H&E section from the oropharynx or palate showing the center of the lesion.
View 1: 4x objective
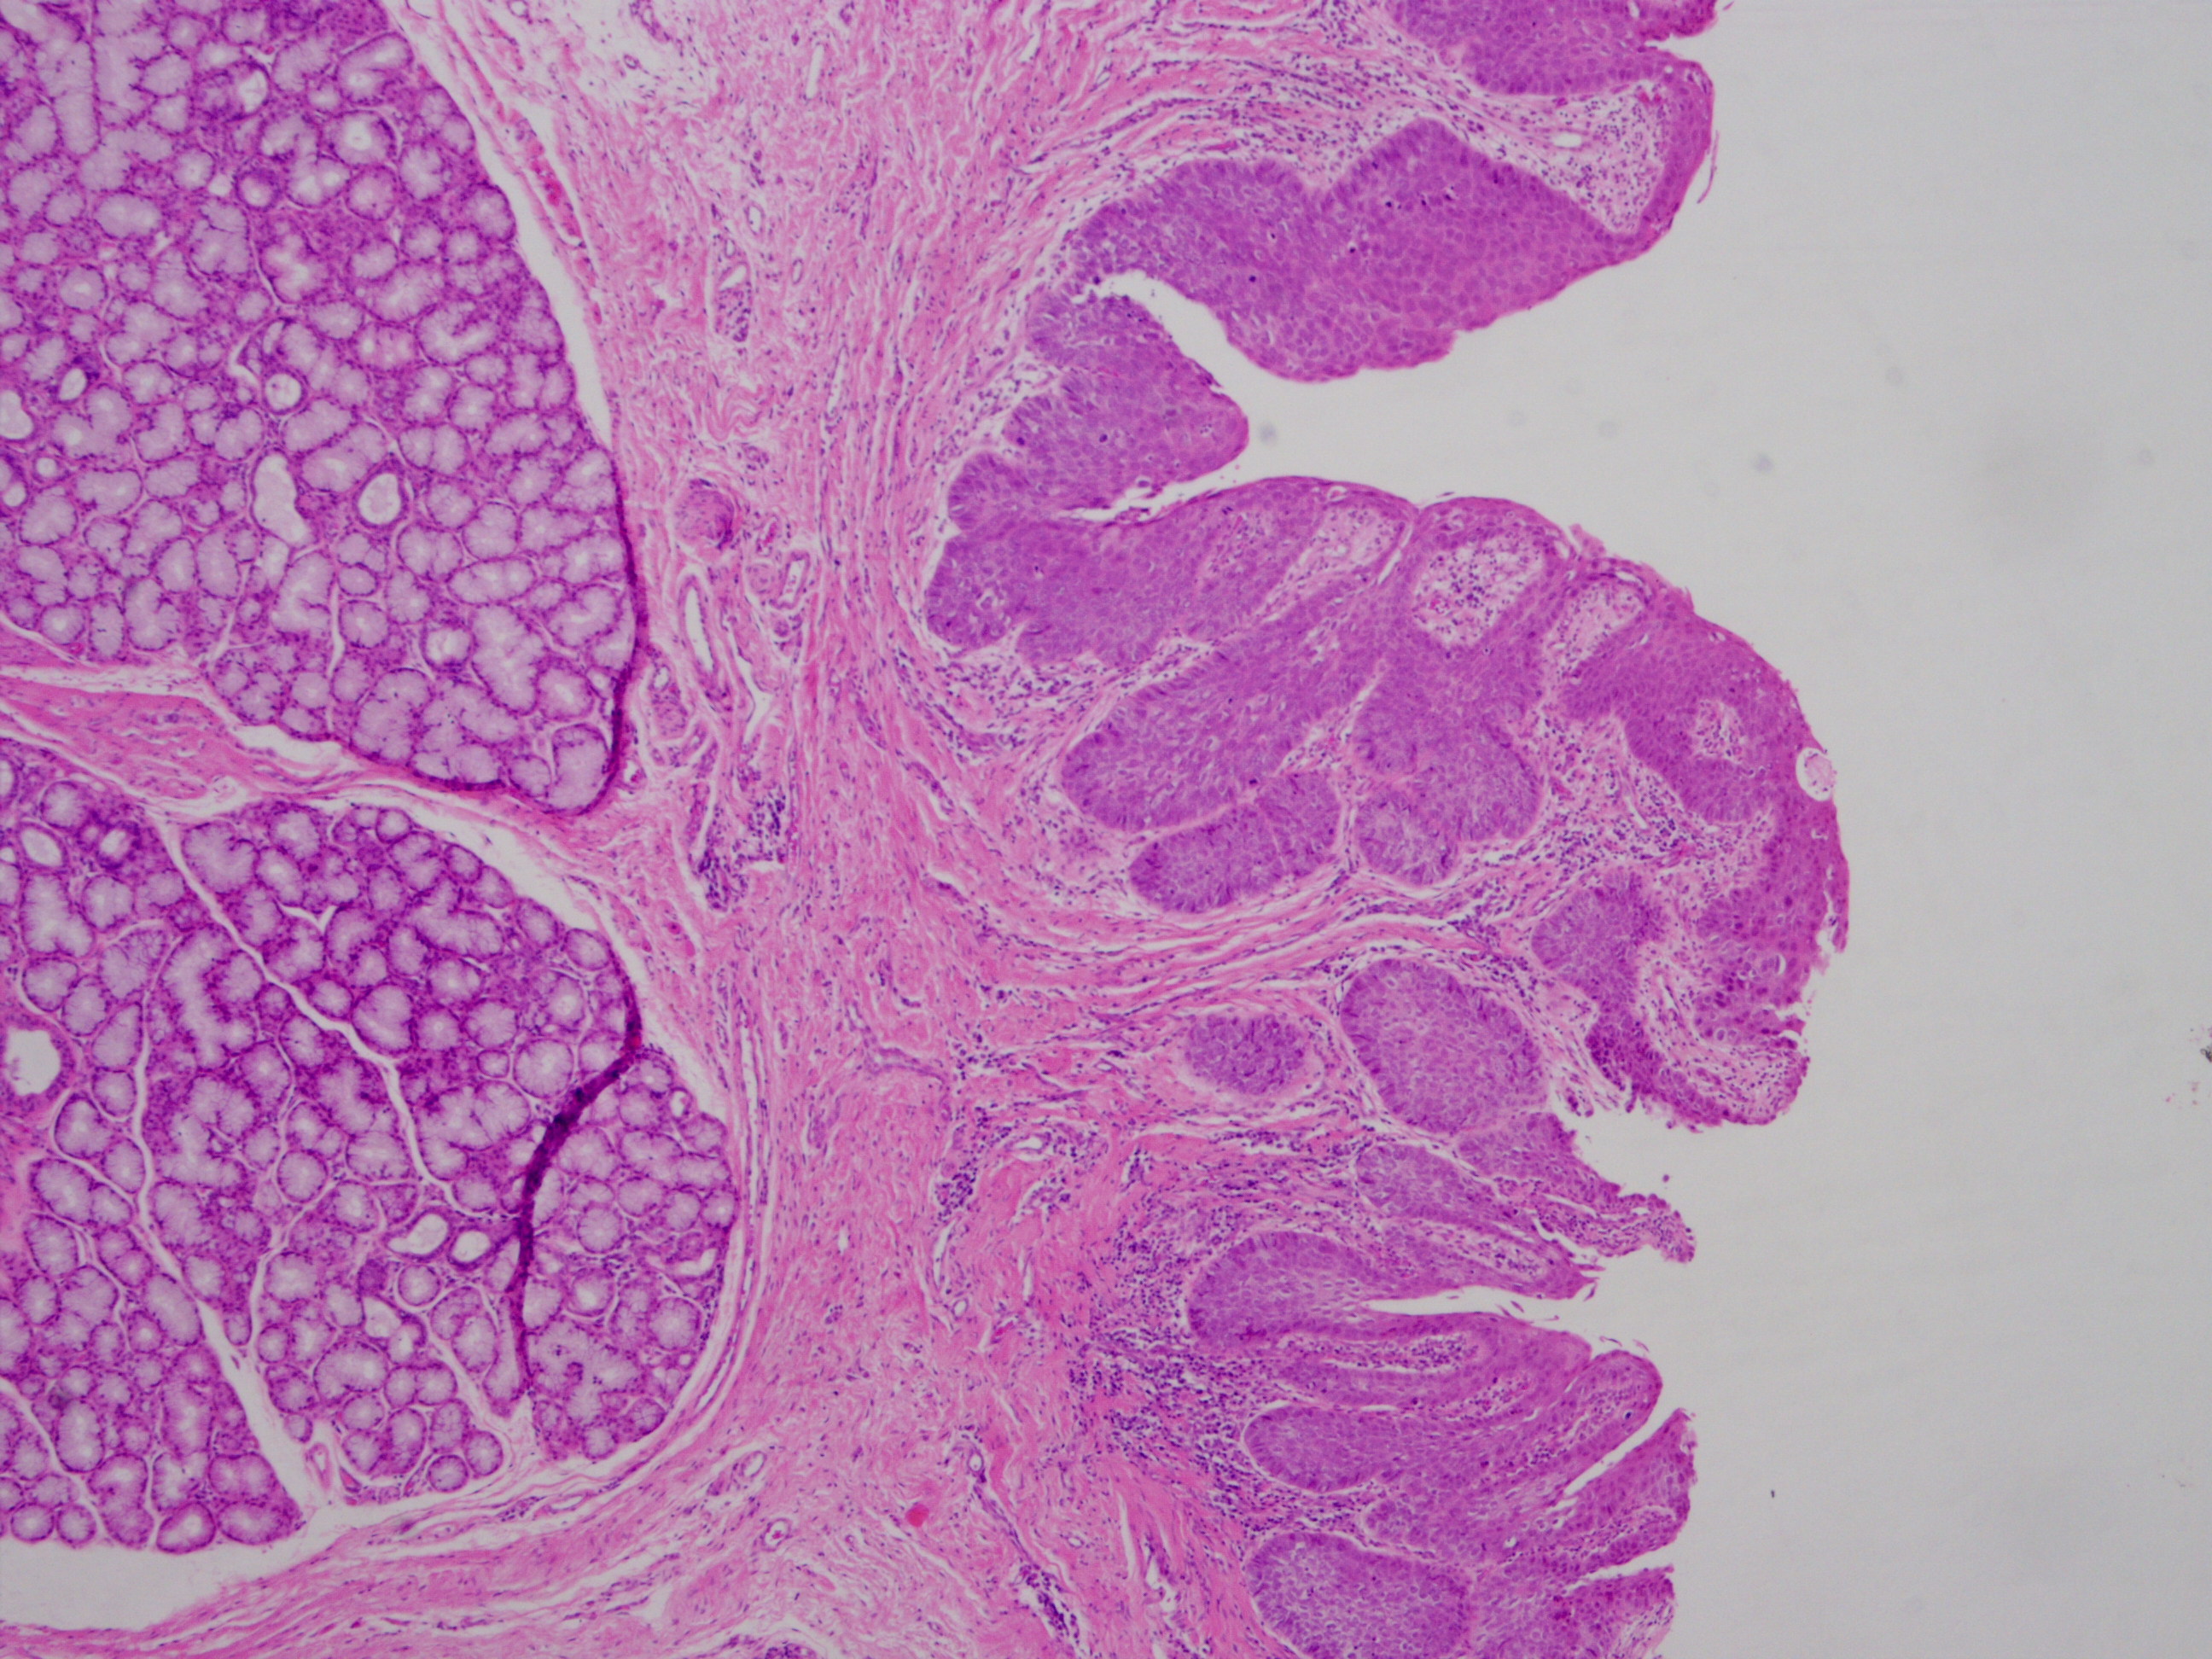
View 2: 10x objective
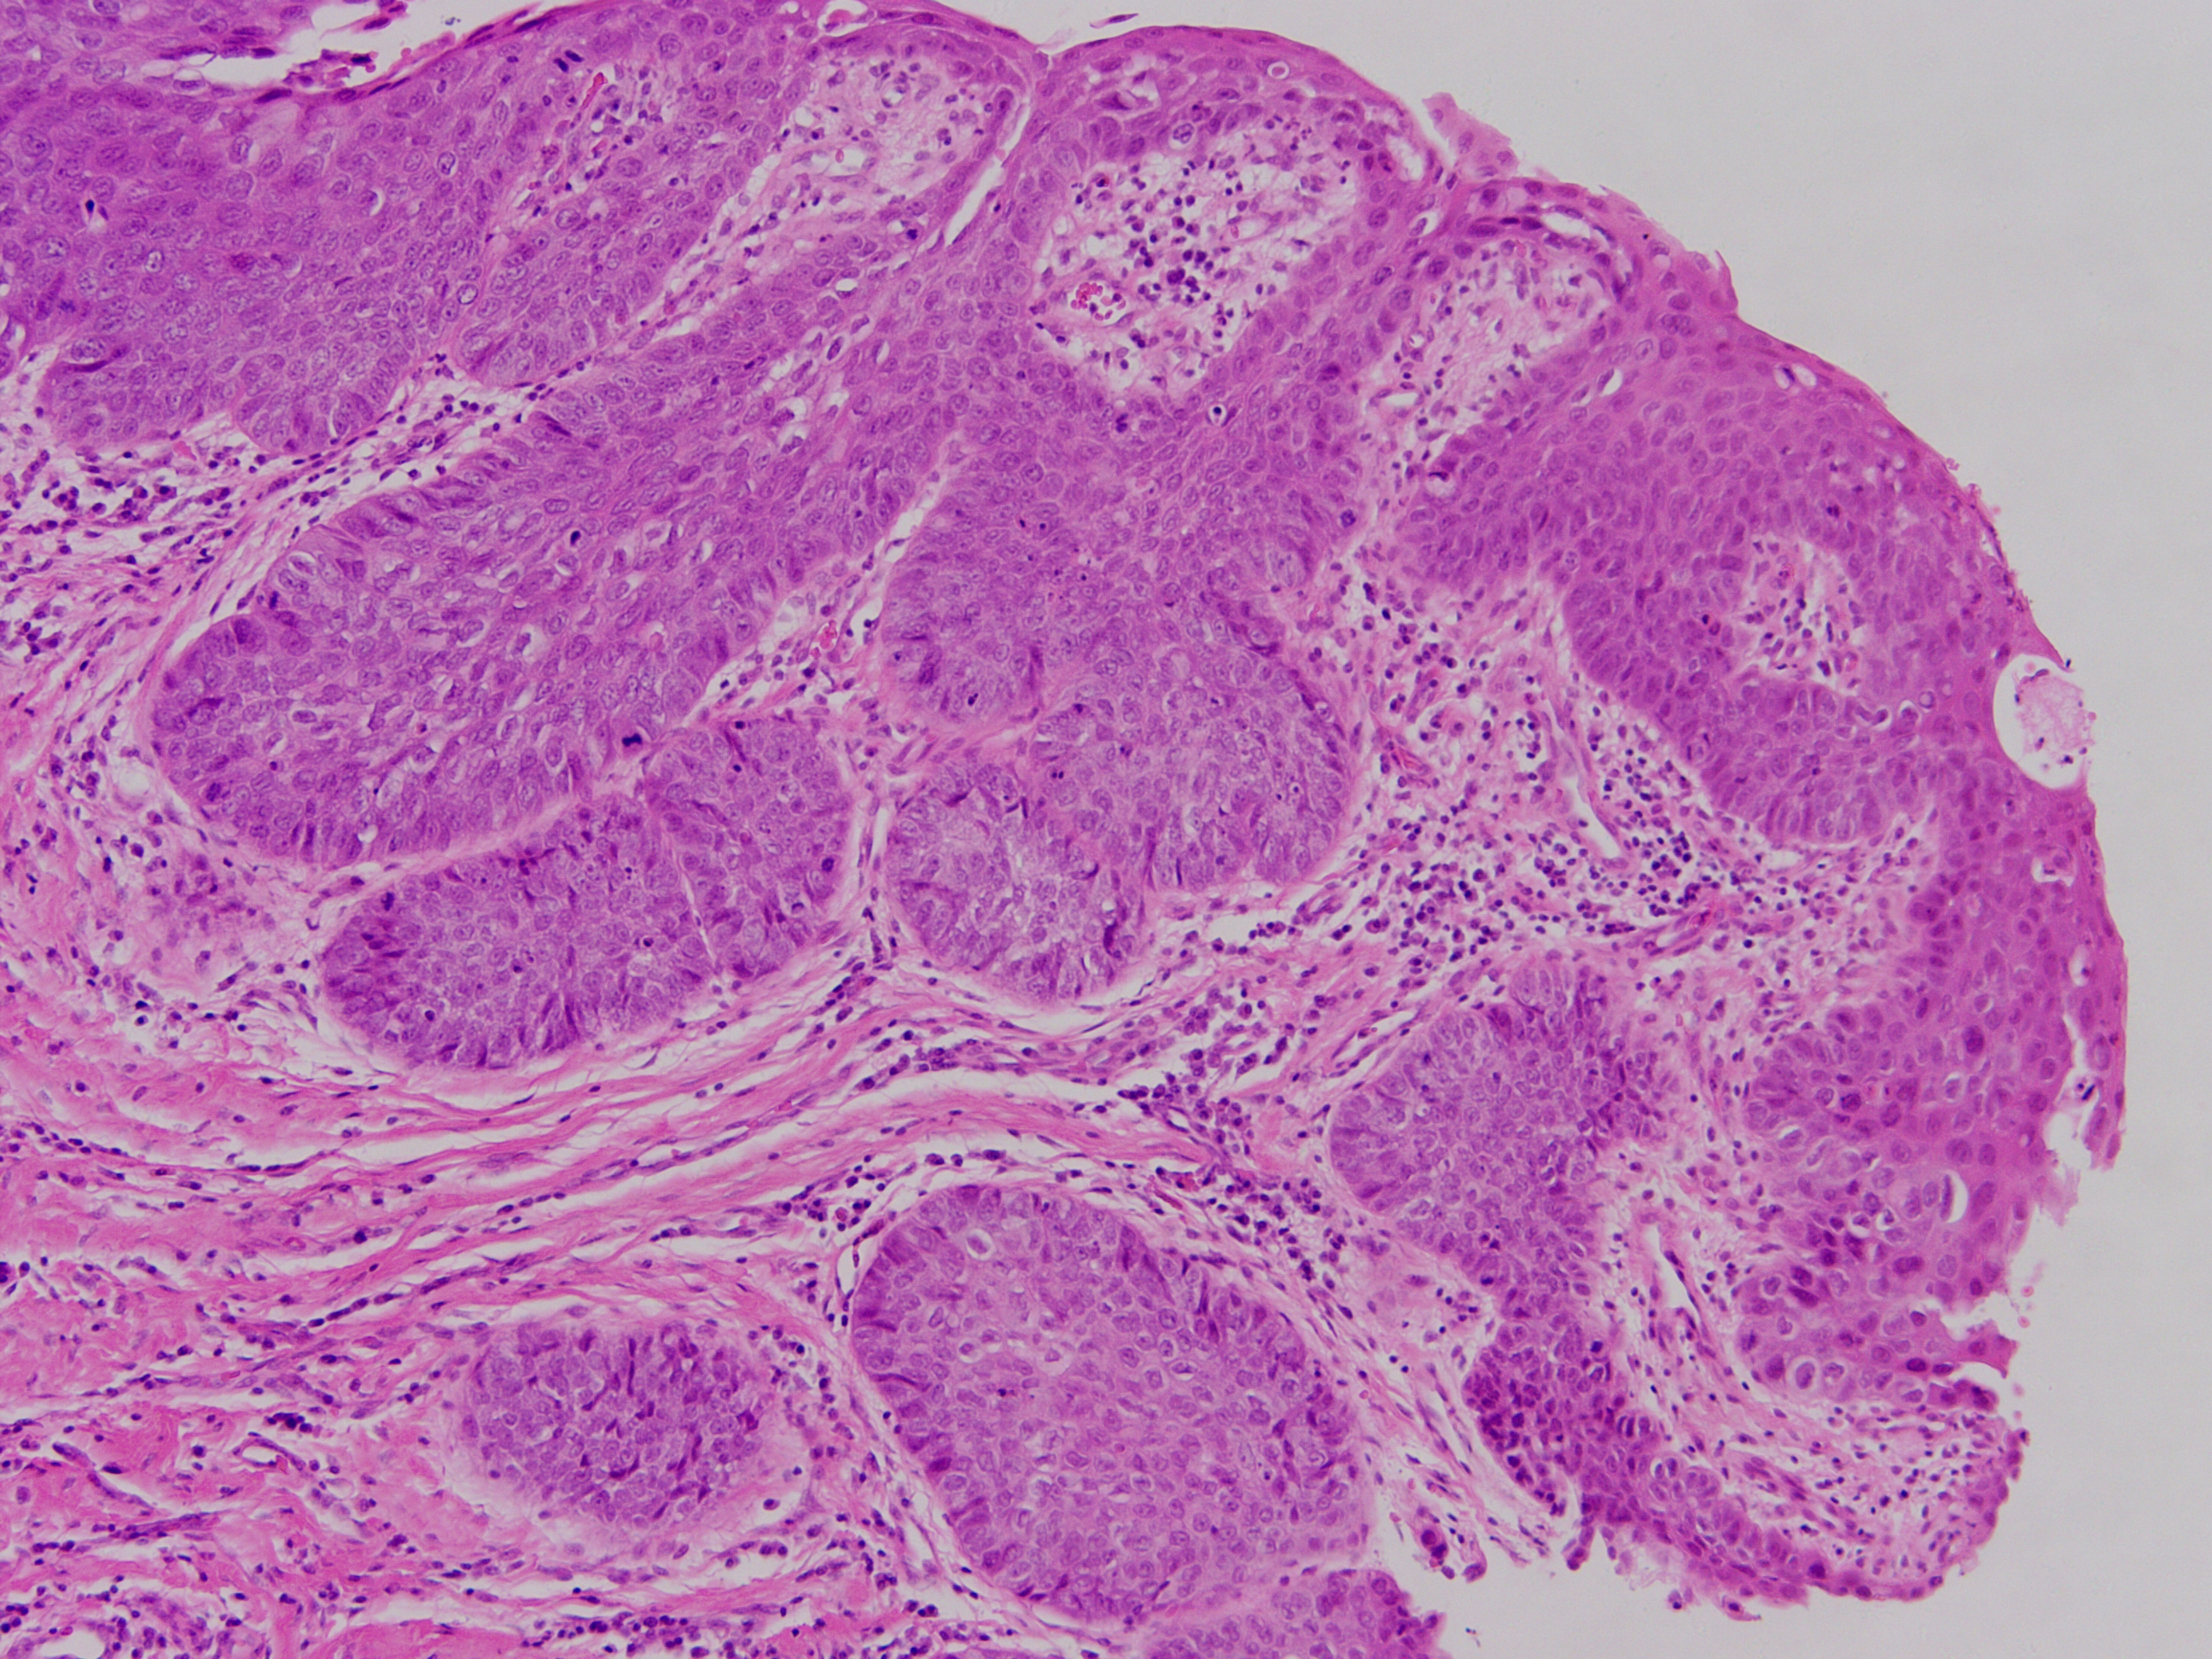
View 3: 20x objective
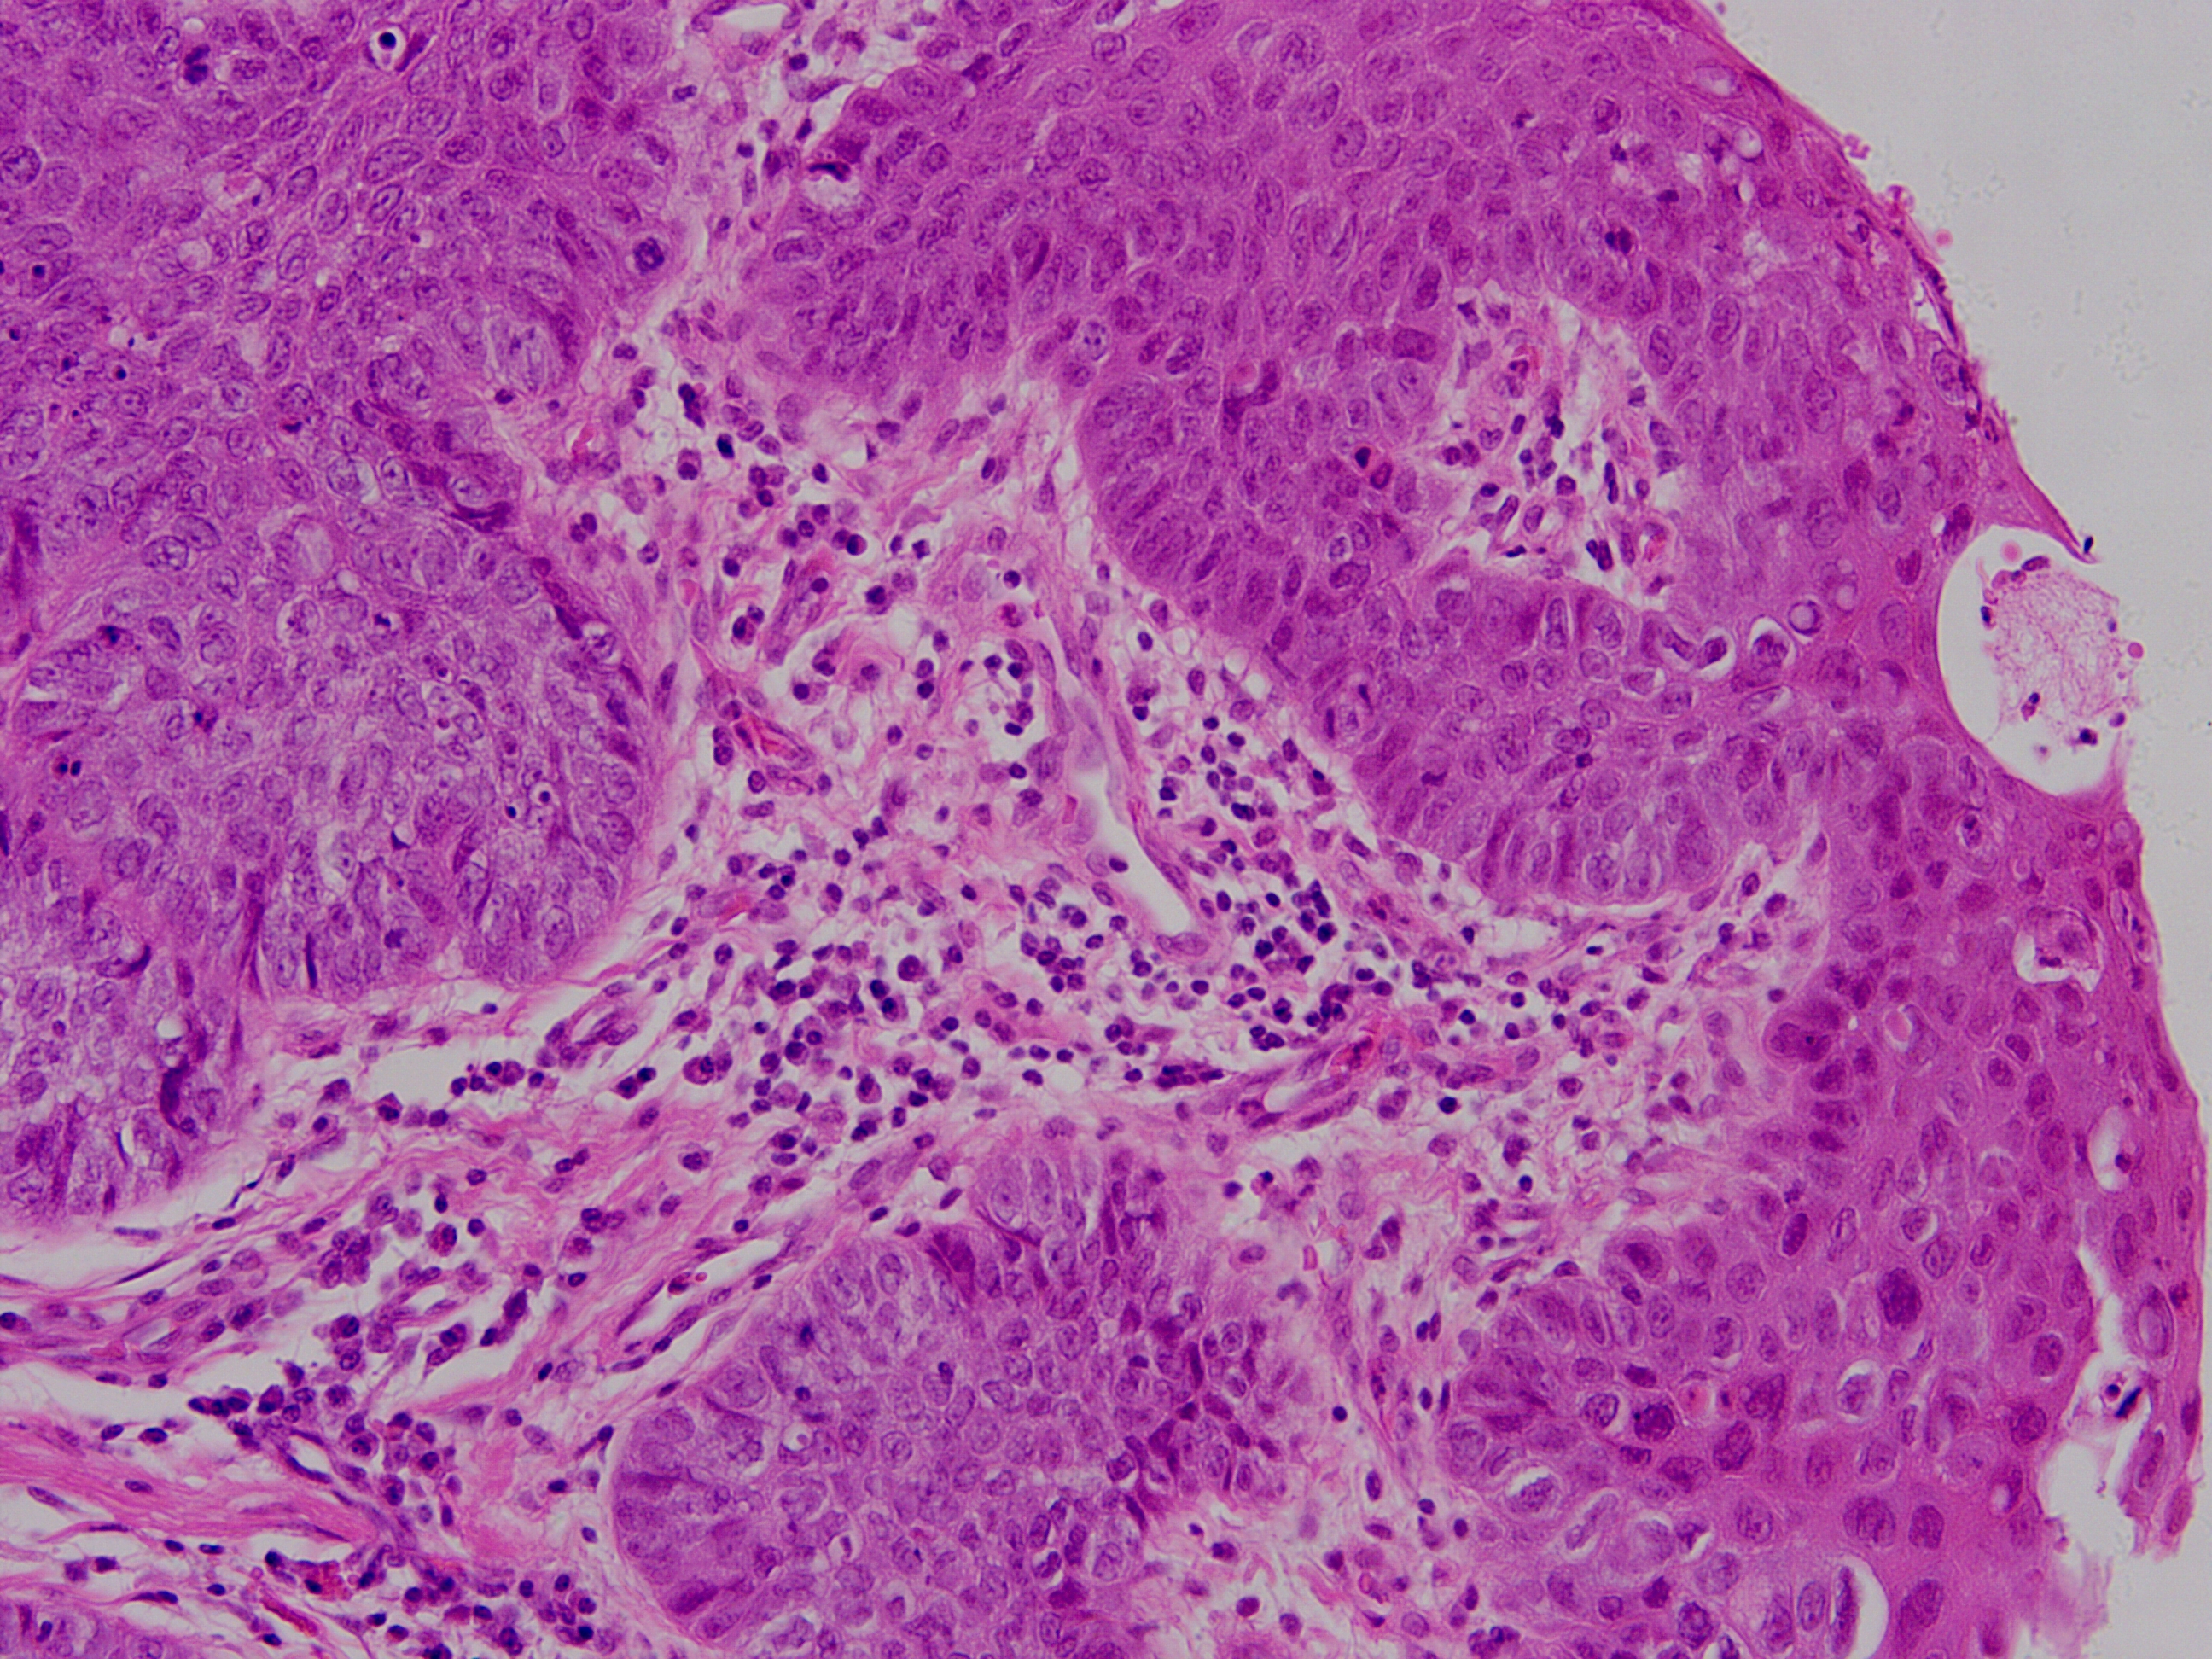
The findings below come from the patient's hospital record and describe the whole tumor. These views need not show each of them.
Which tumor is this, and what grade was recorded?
Squamous cell carcinoma, well differentiated.
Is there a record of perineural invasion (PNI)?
No.
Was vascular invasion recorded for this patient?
No.
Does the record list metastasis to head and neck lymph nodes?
No.
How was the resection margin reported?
Negative.